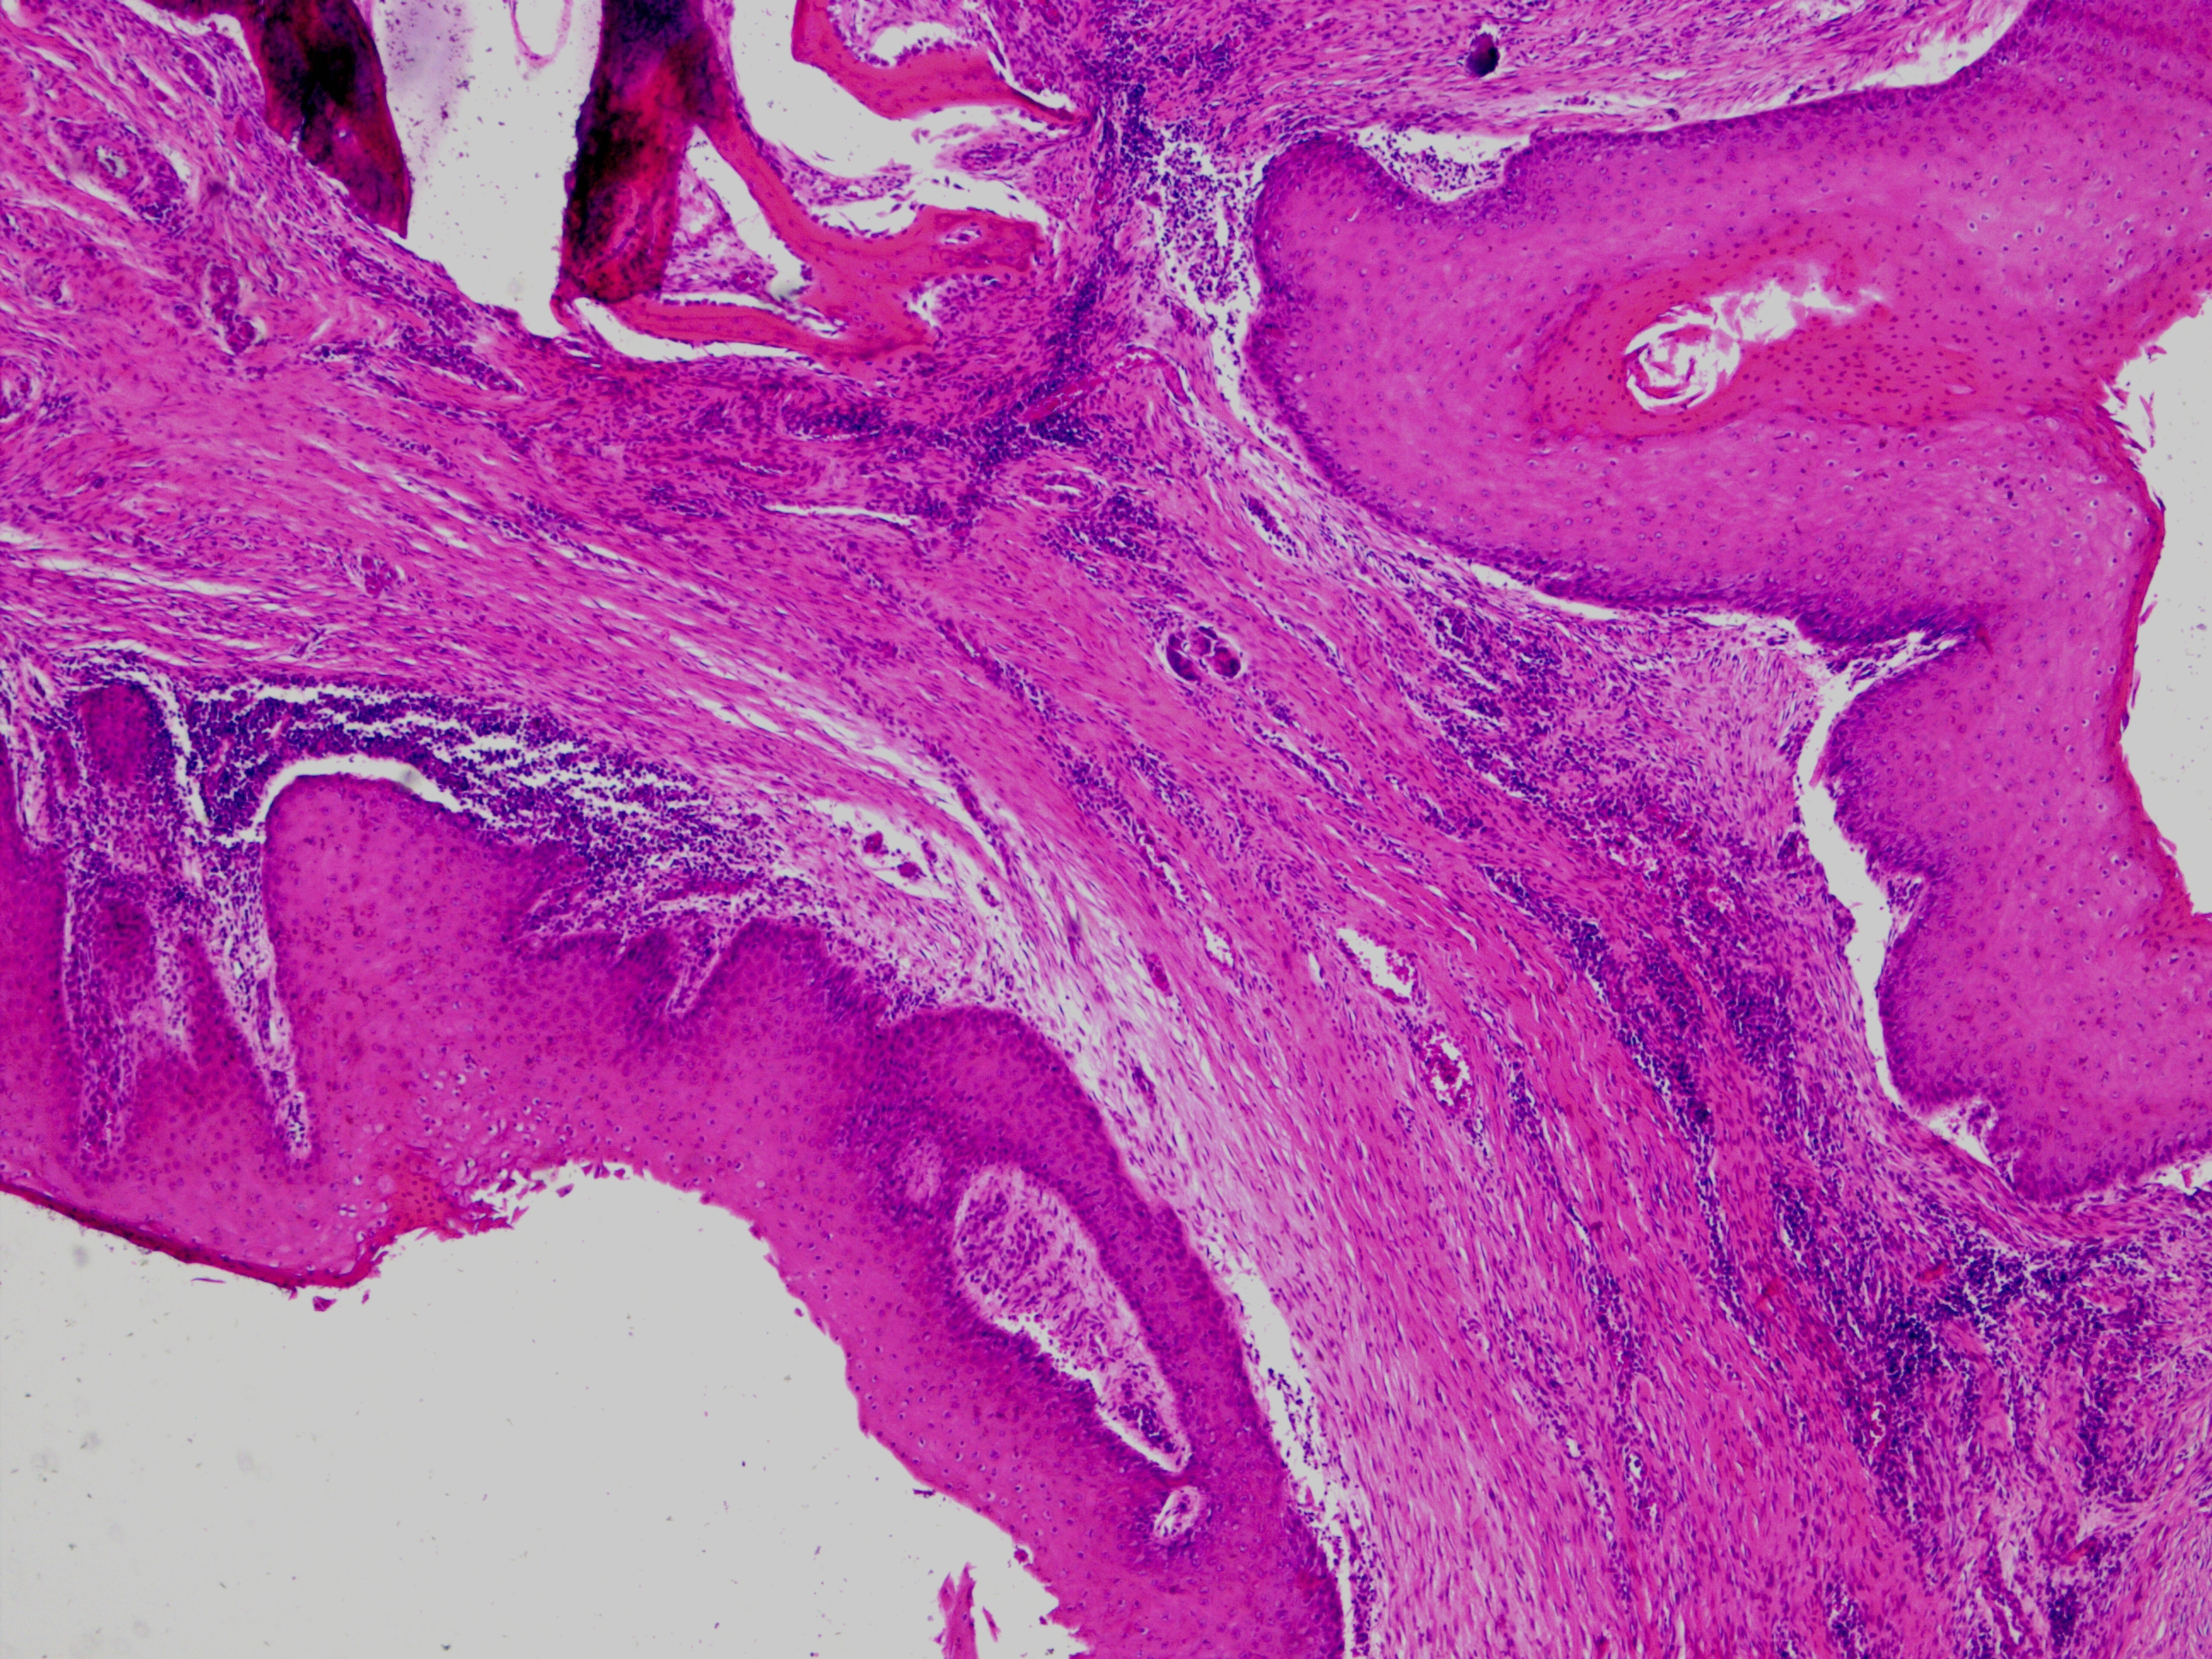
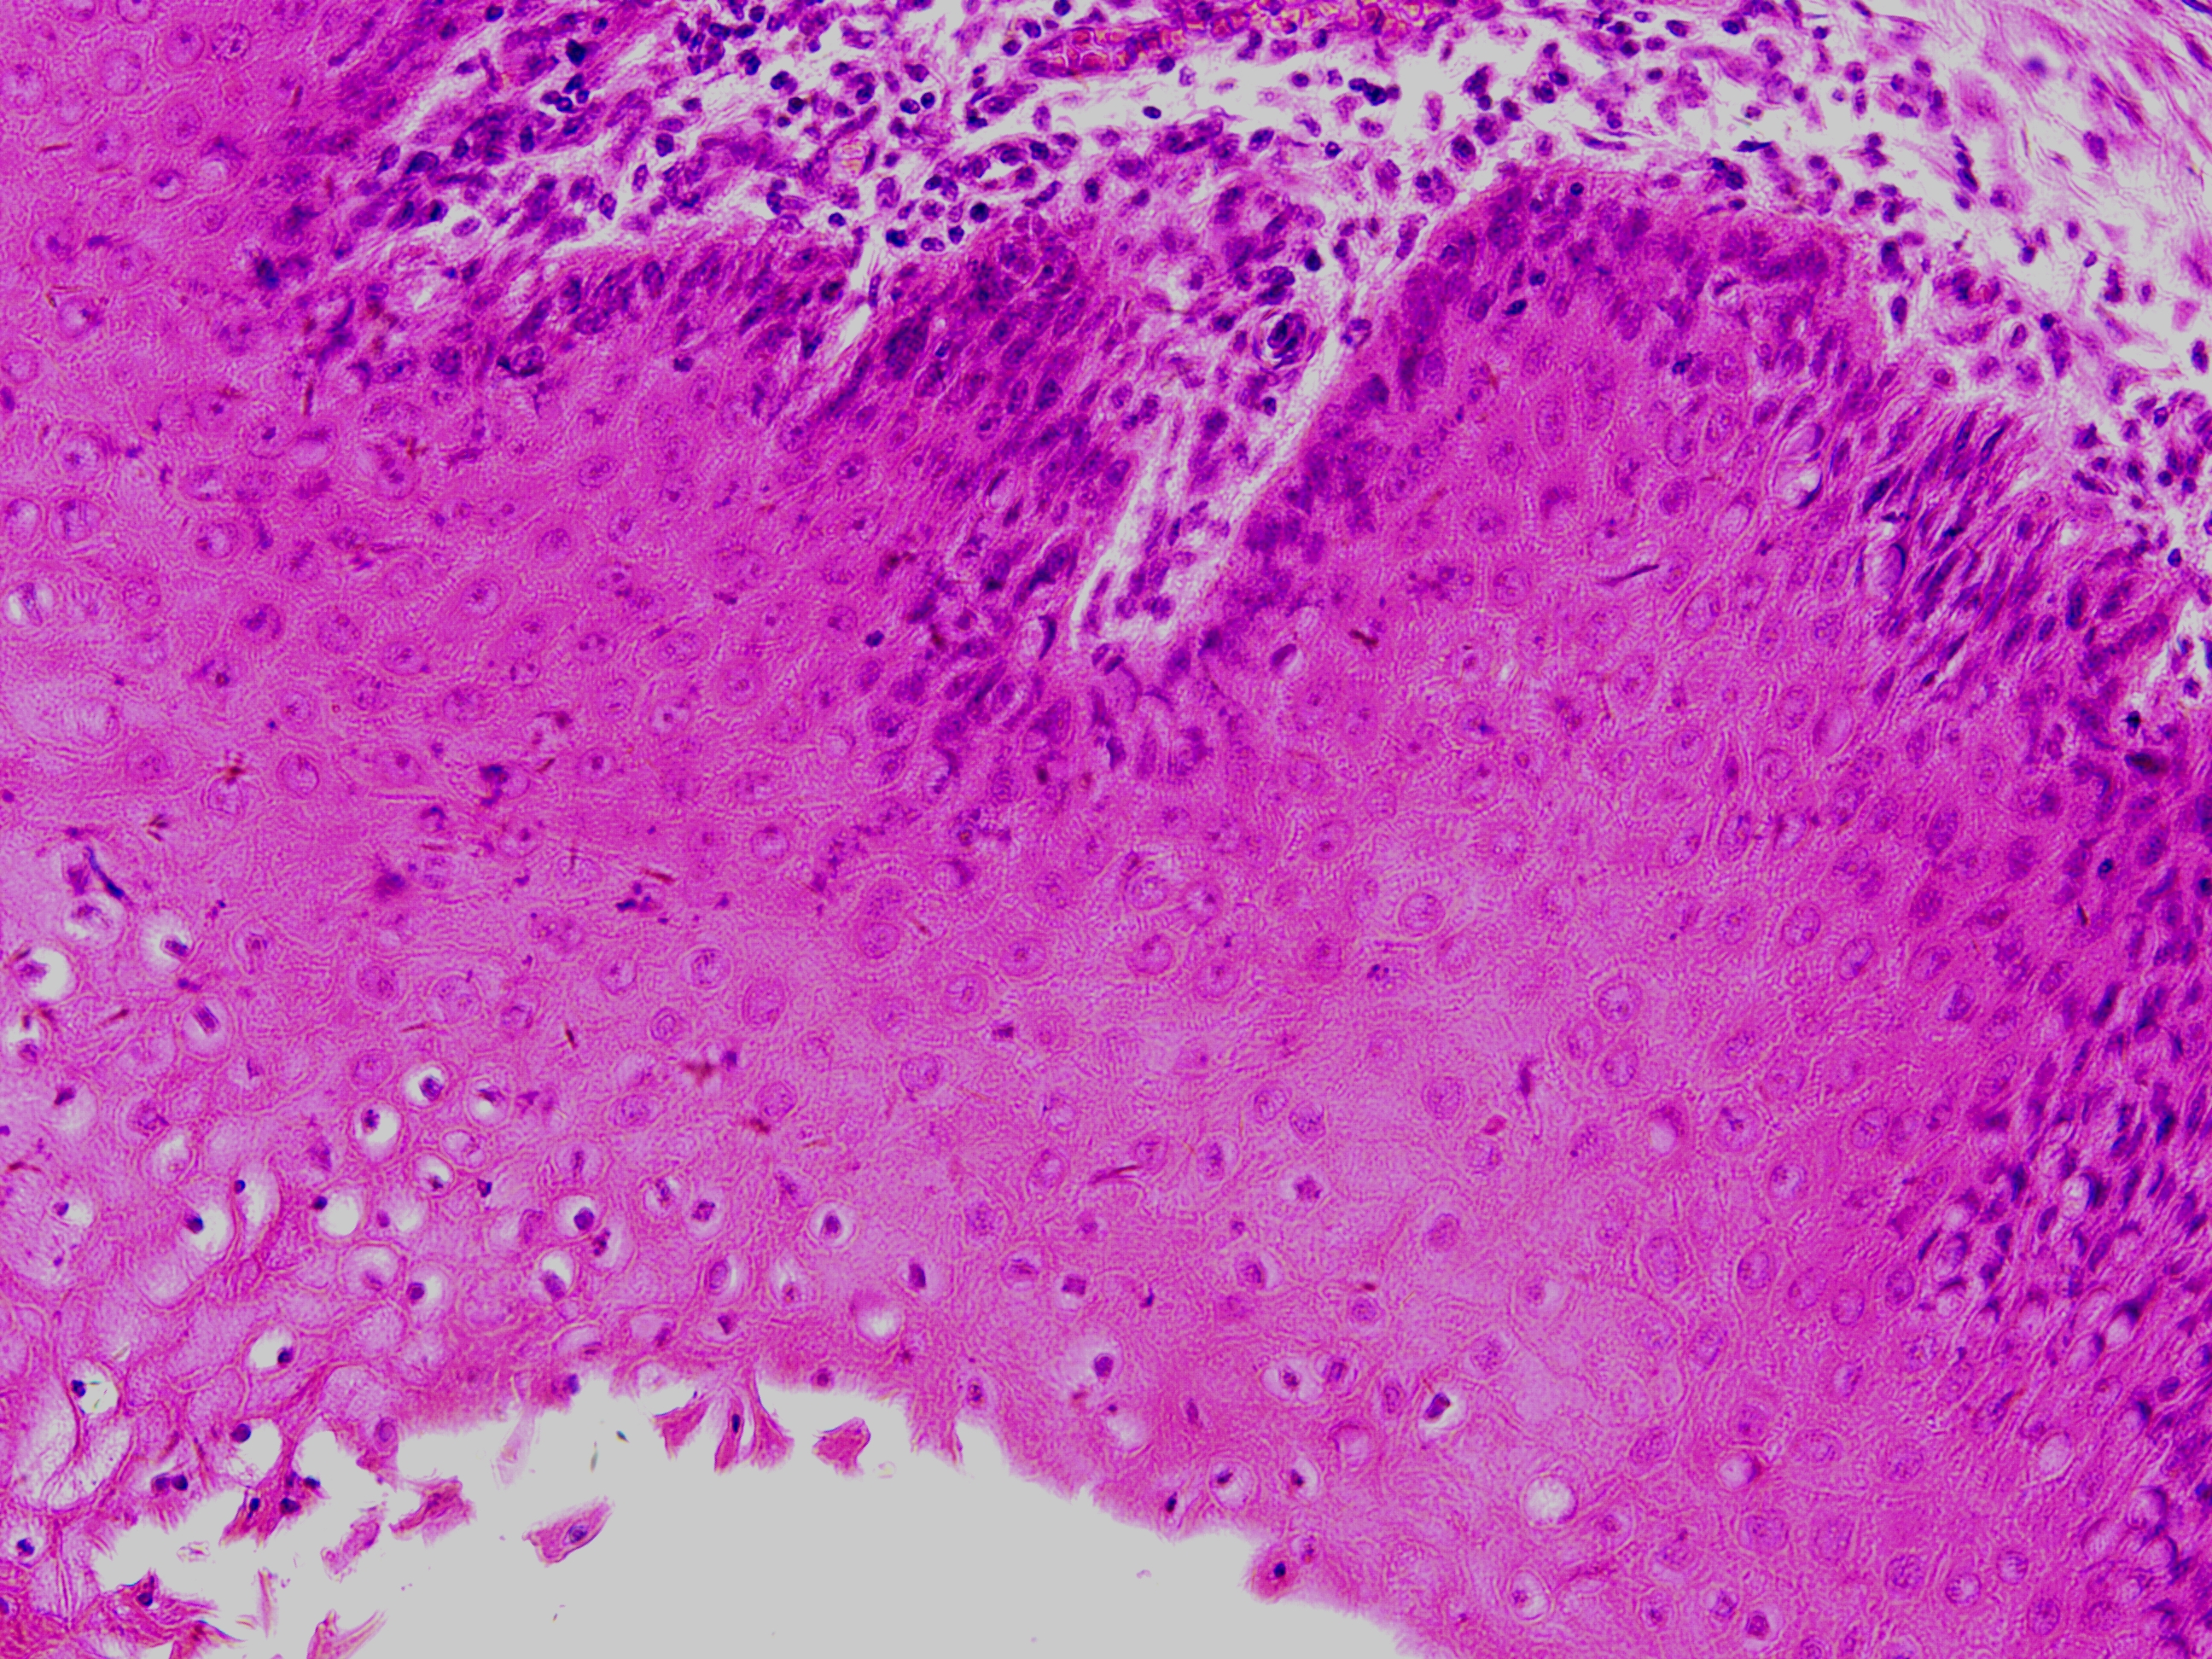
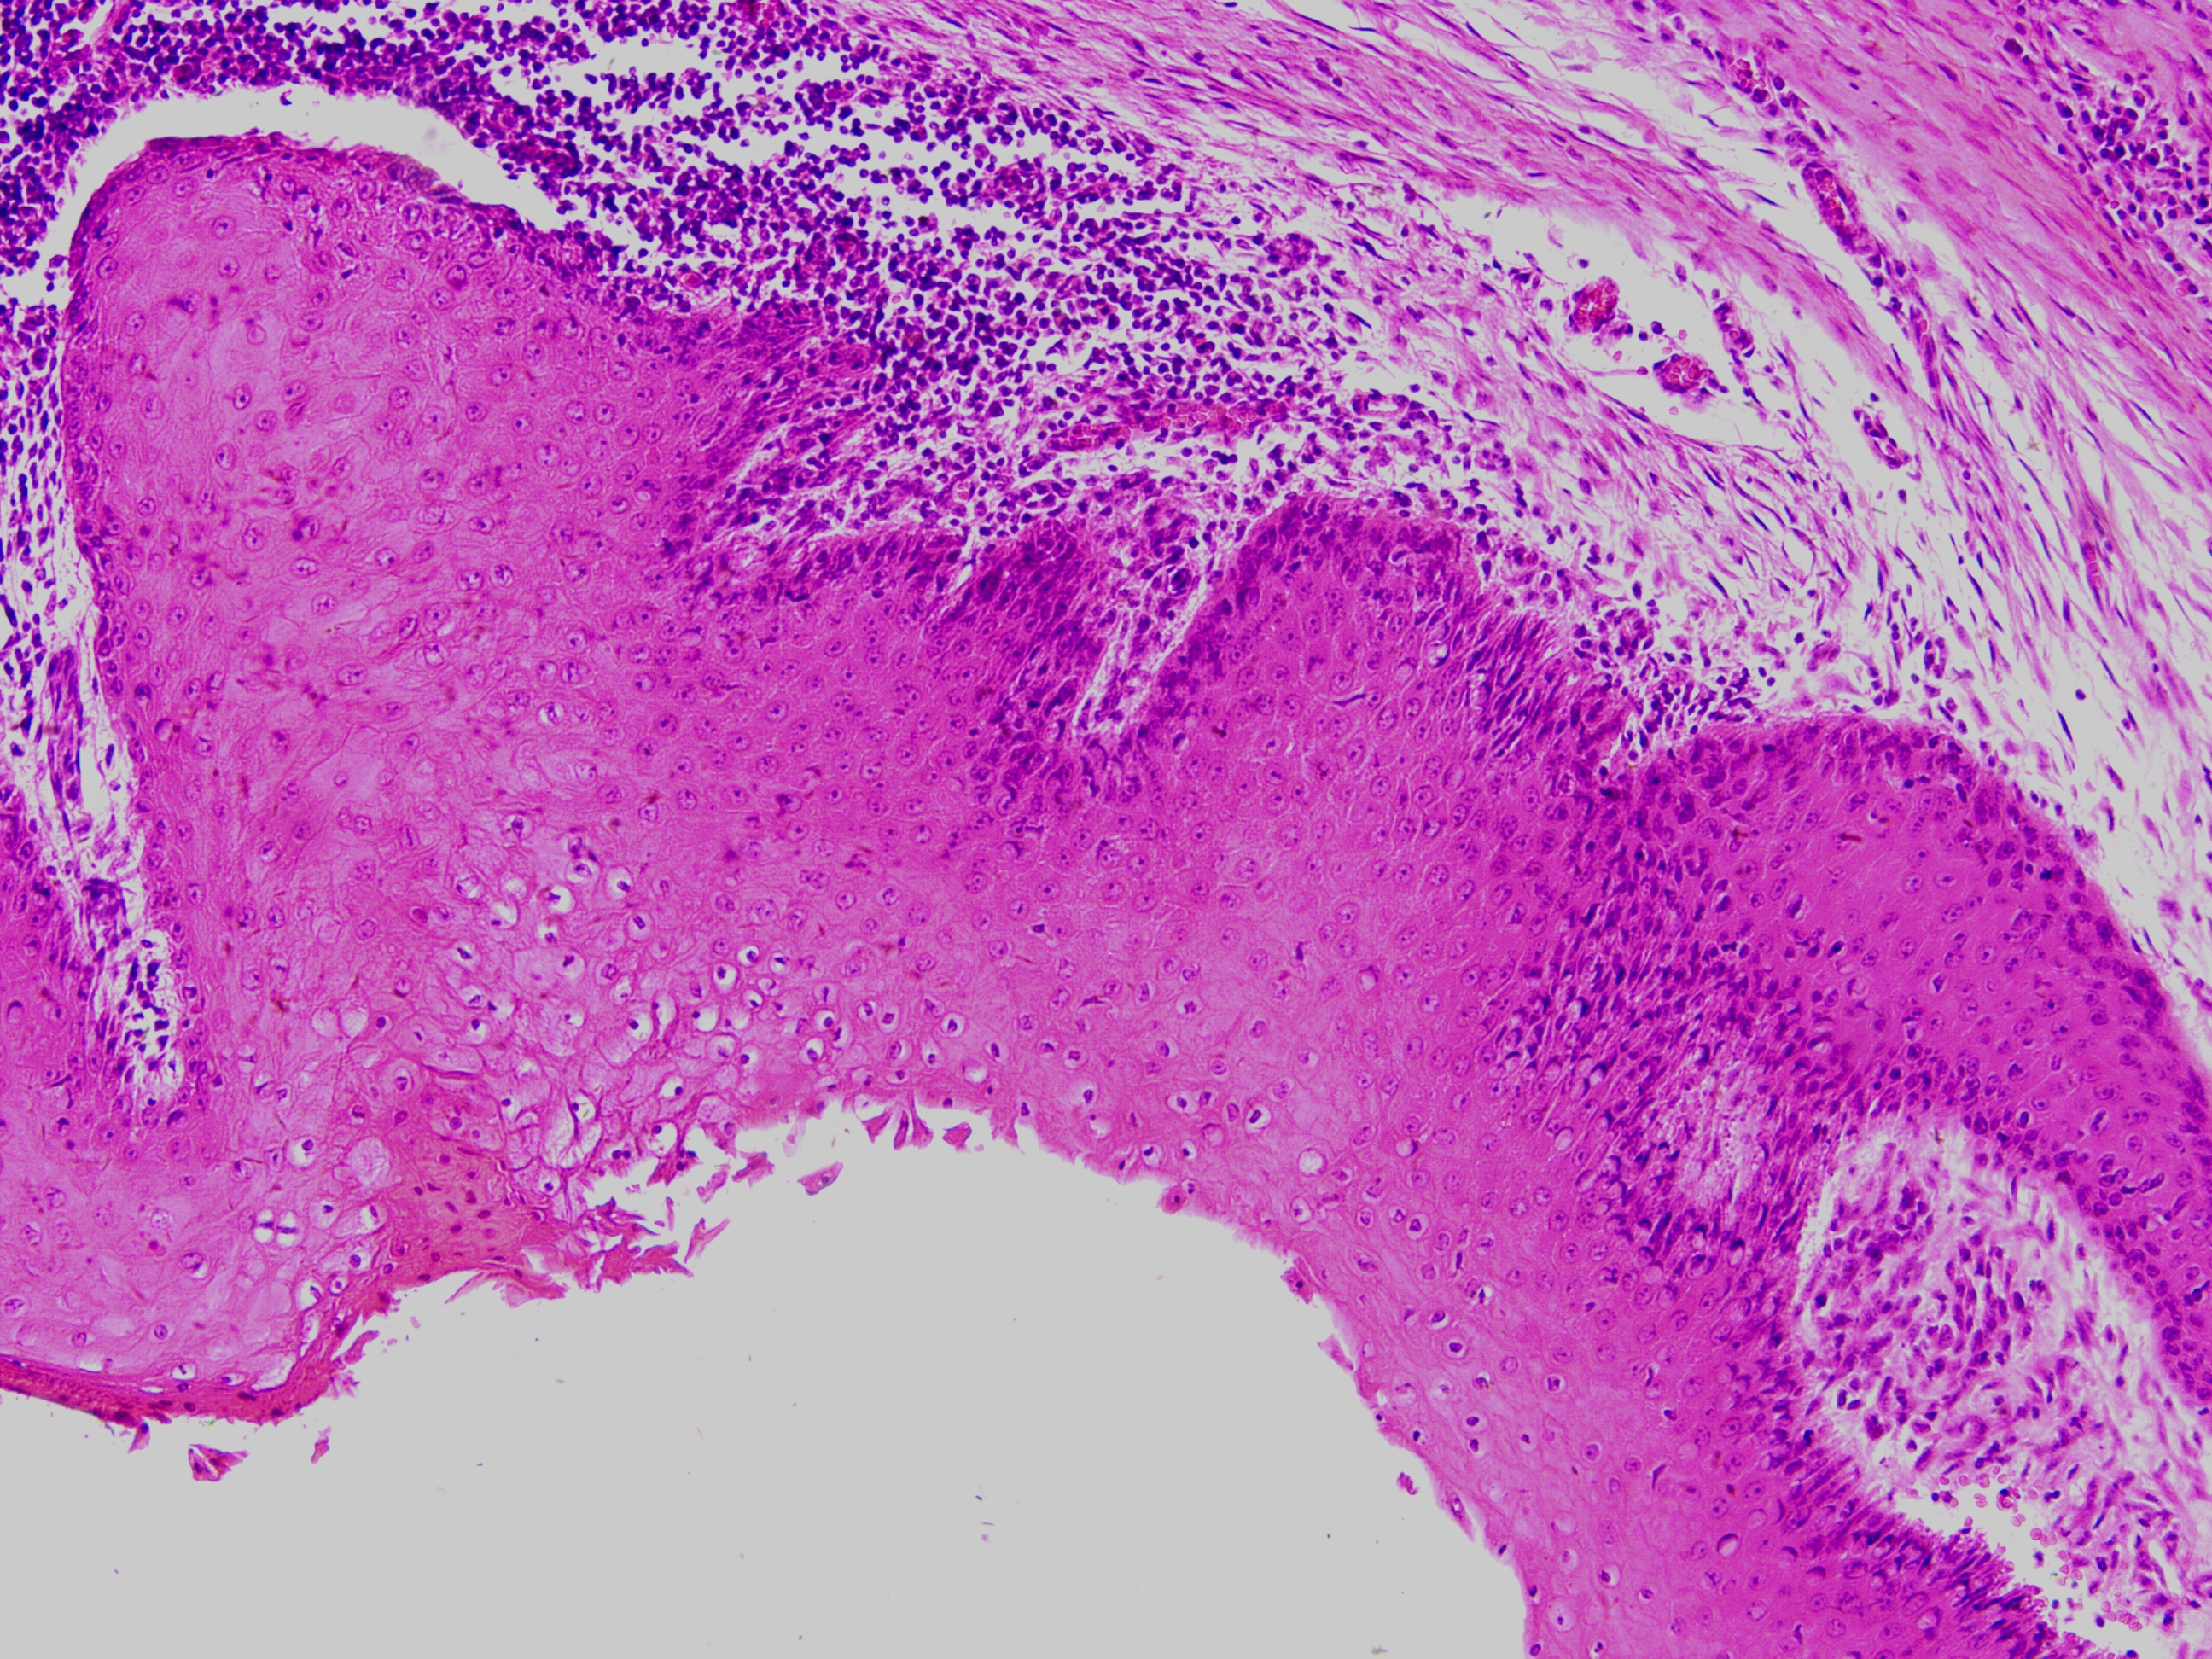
H&E section from the gingiva or jaw showing the lesion at ×40, ×200 and ×100, in that order.
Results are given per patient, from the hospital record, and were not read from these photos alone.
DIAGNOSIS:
Well differentiated squamous cell carcinoma (G1).
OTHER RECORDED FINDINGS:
There is no record of perineural invasion, vascular invasion or lymph node metastasis. The resection margin was clear of tumor.